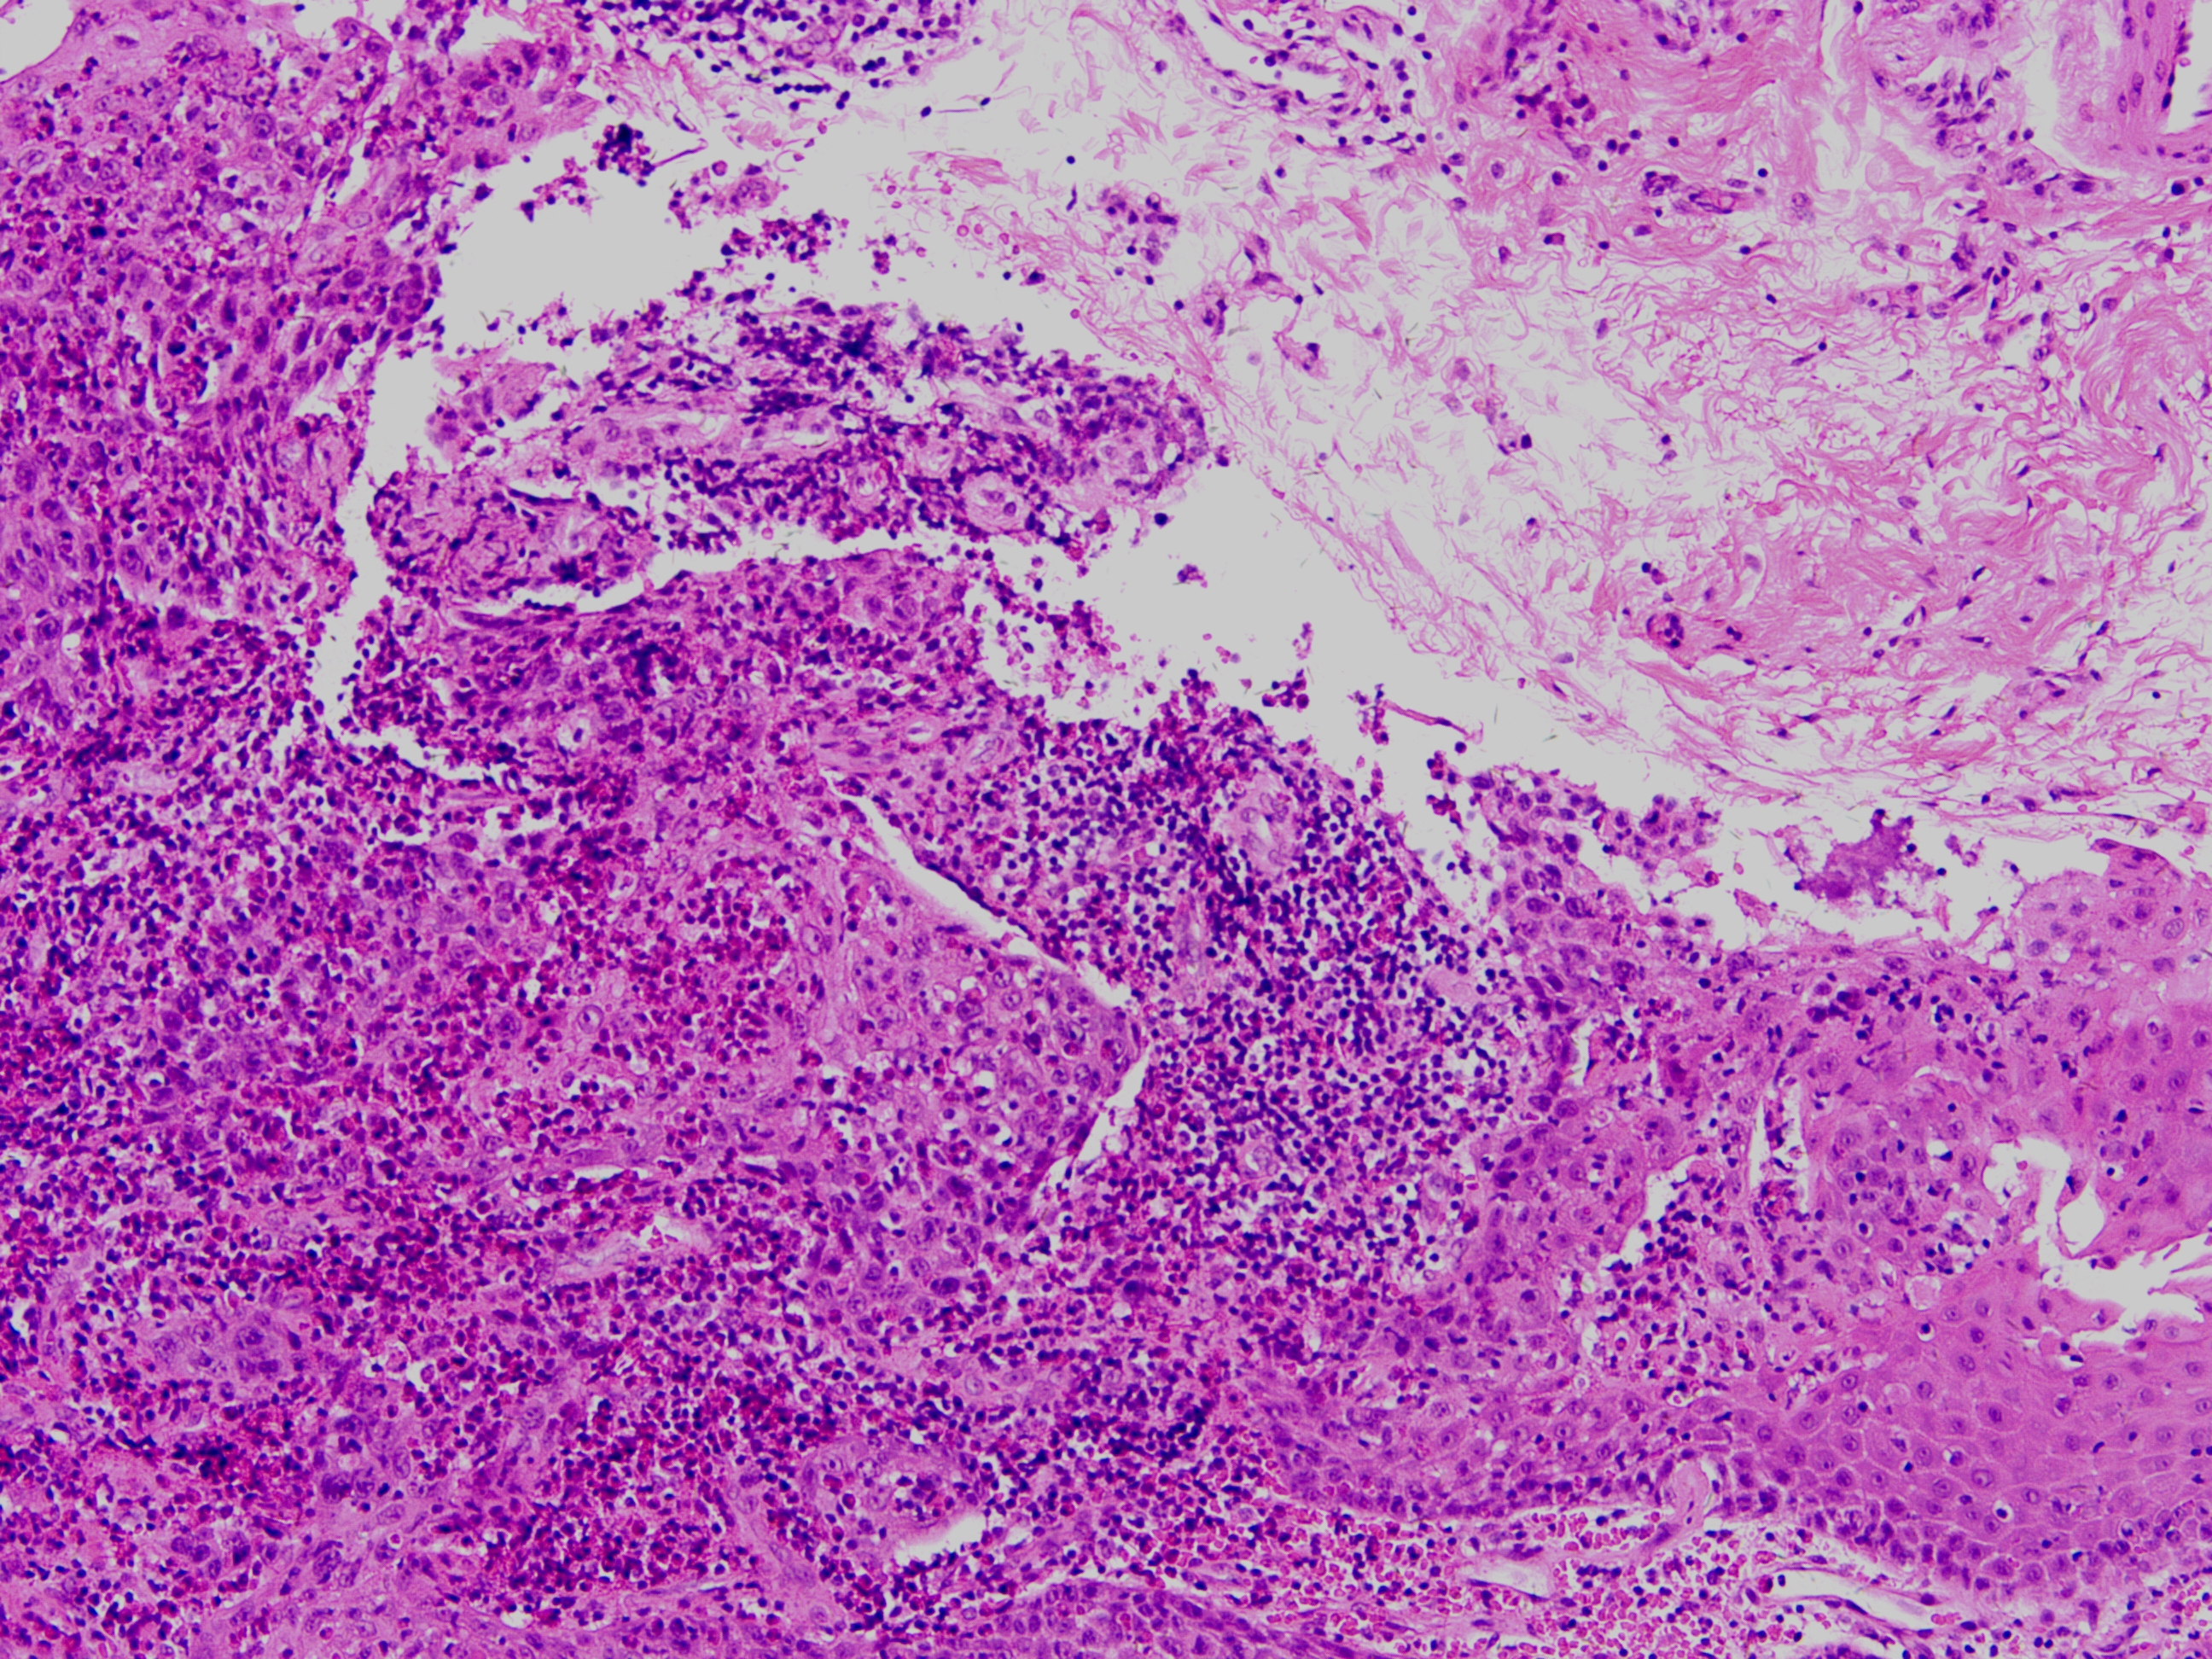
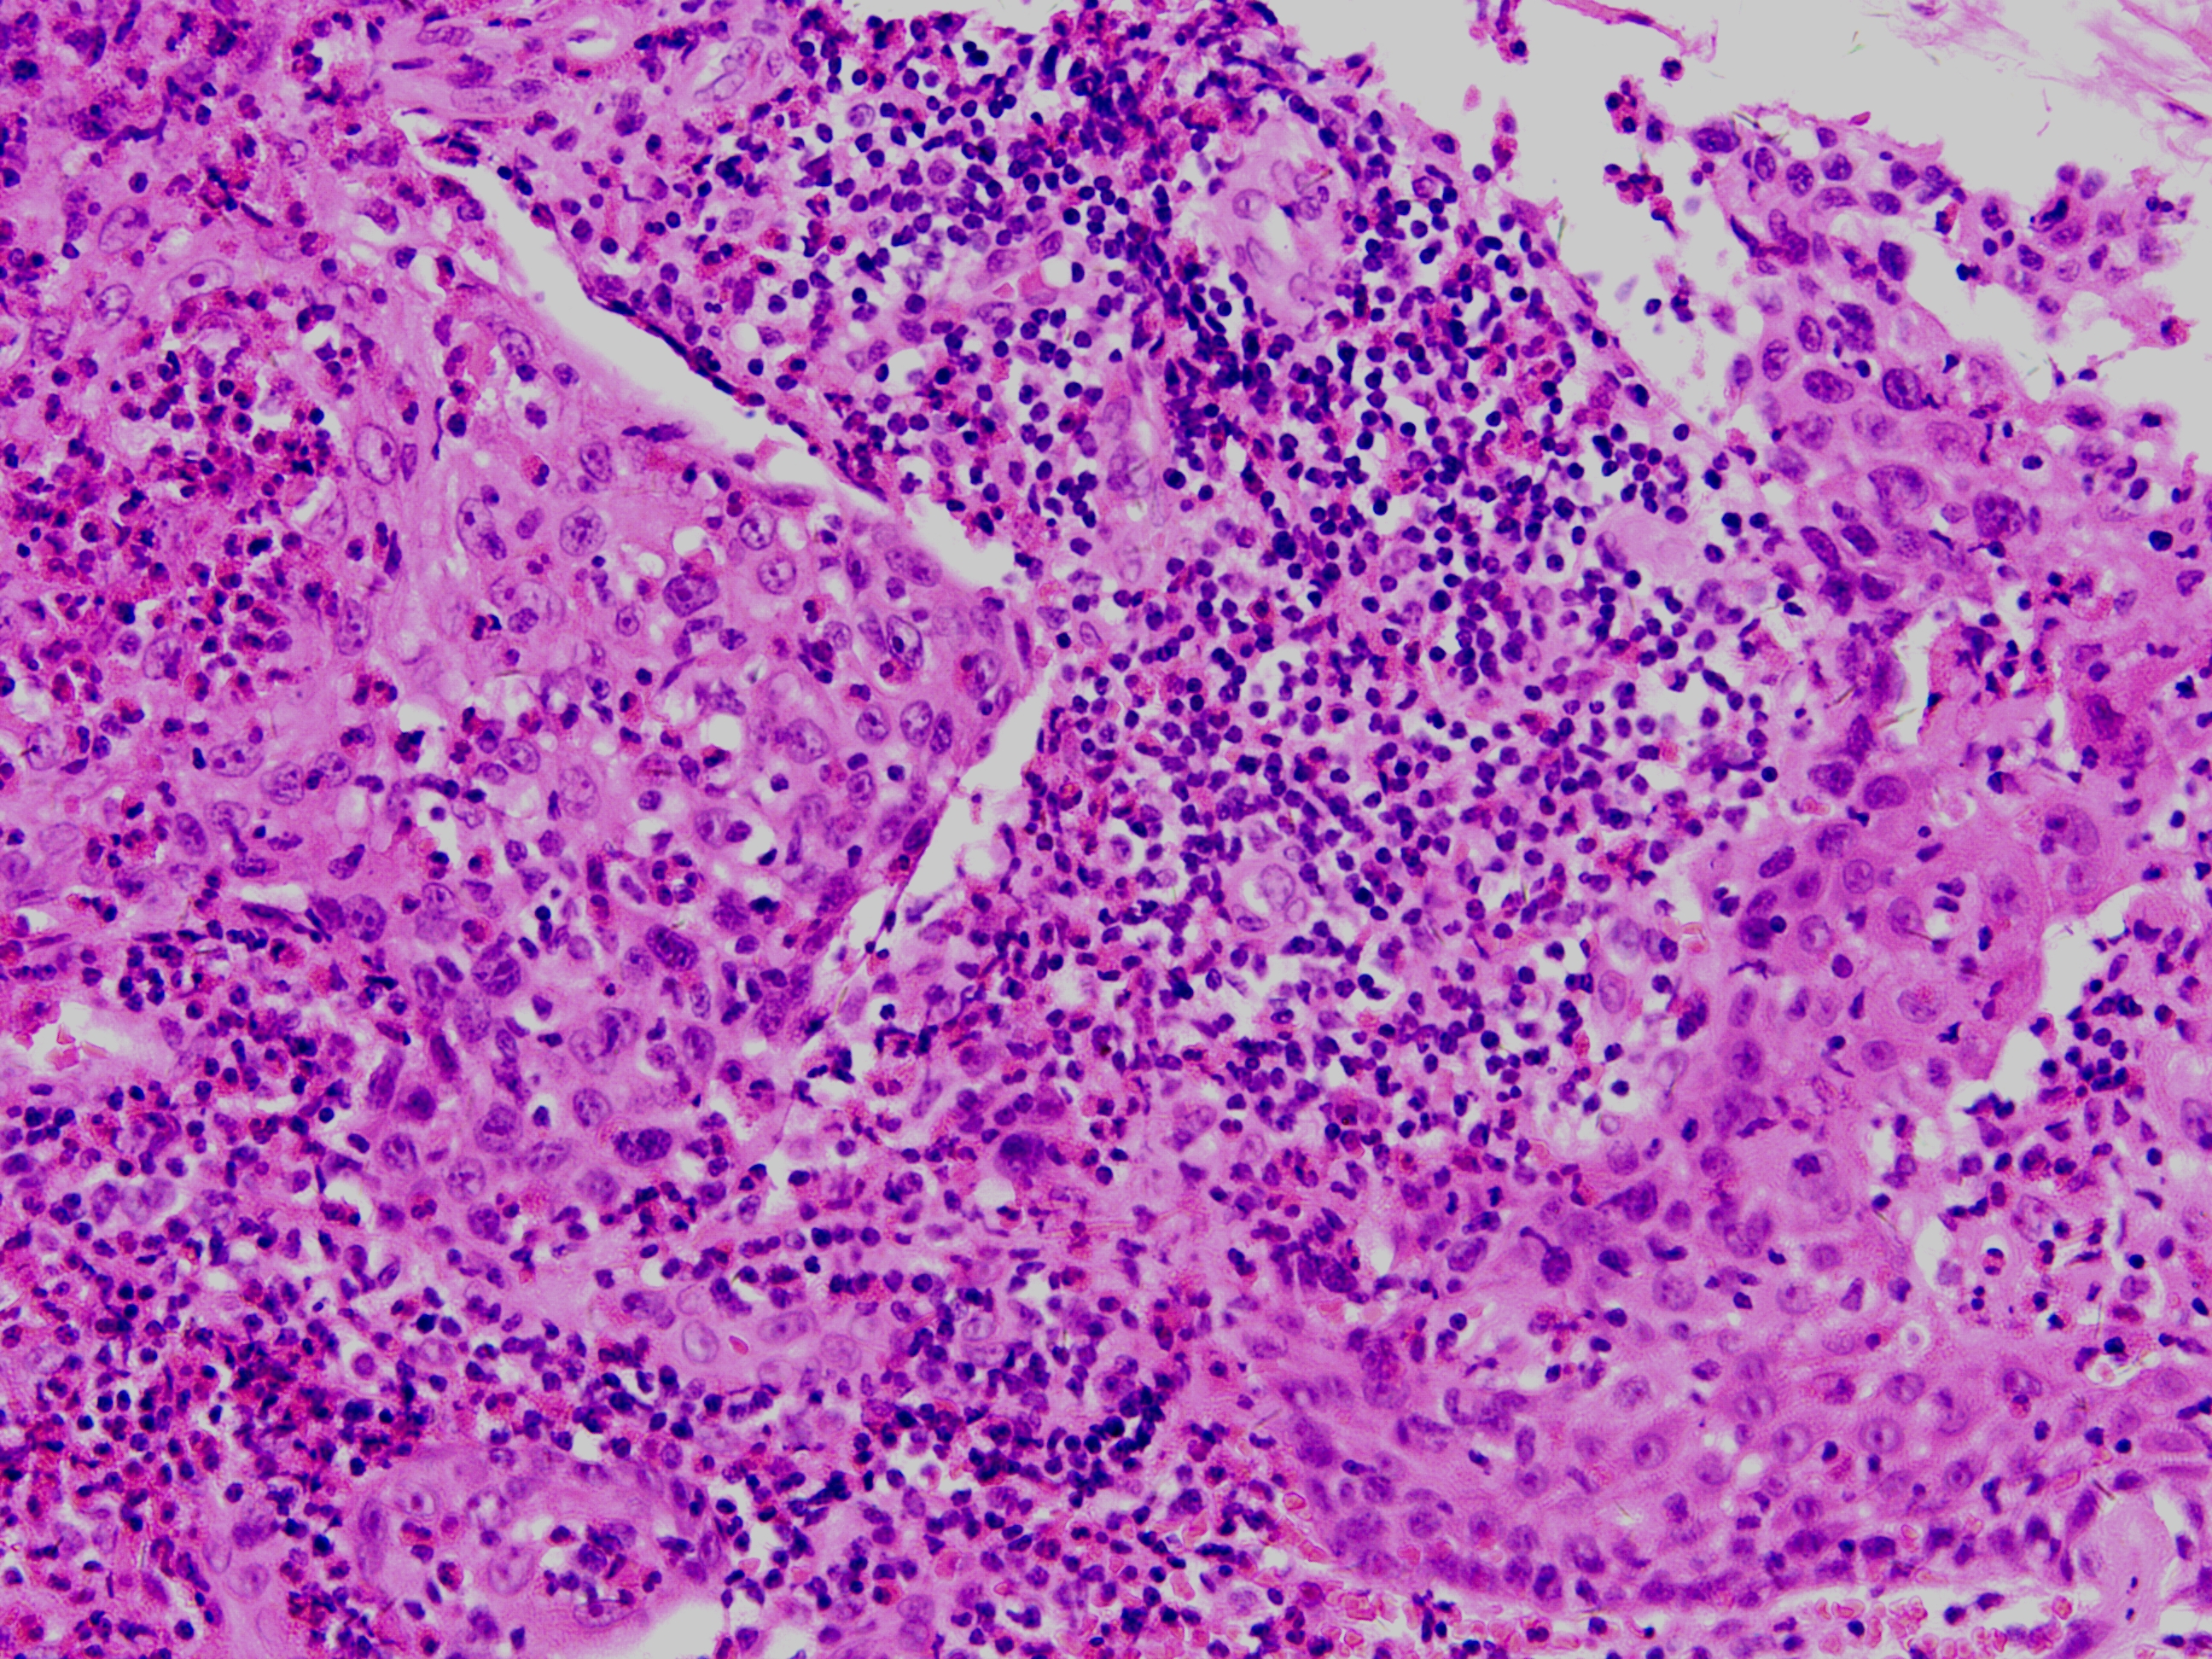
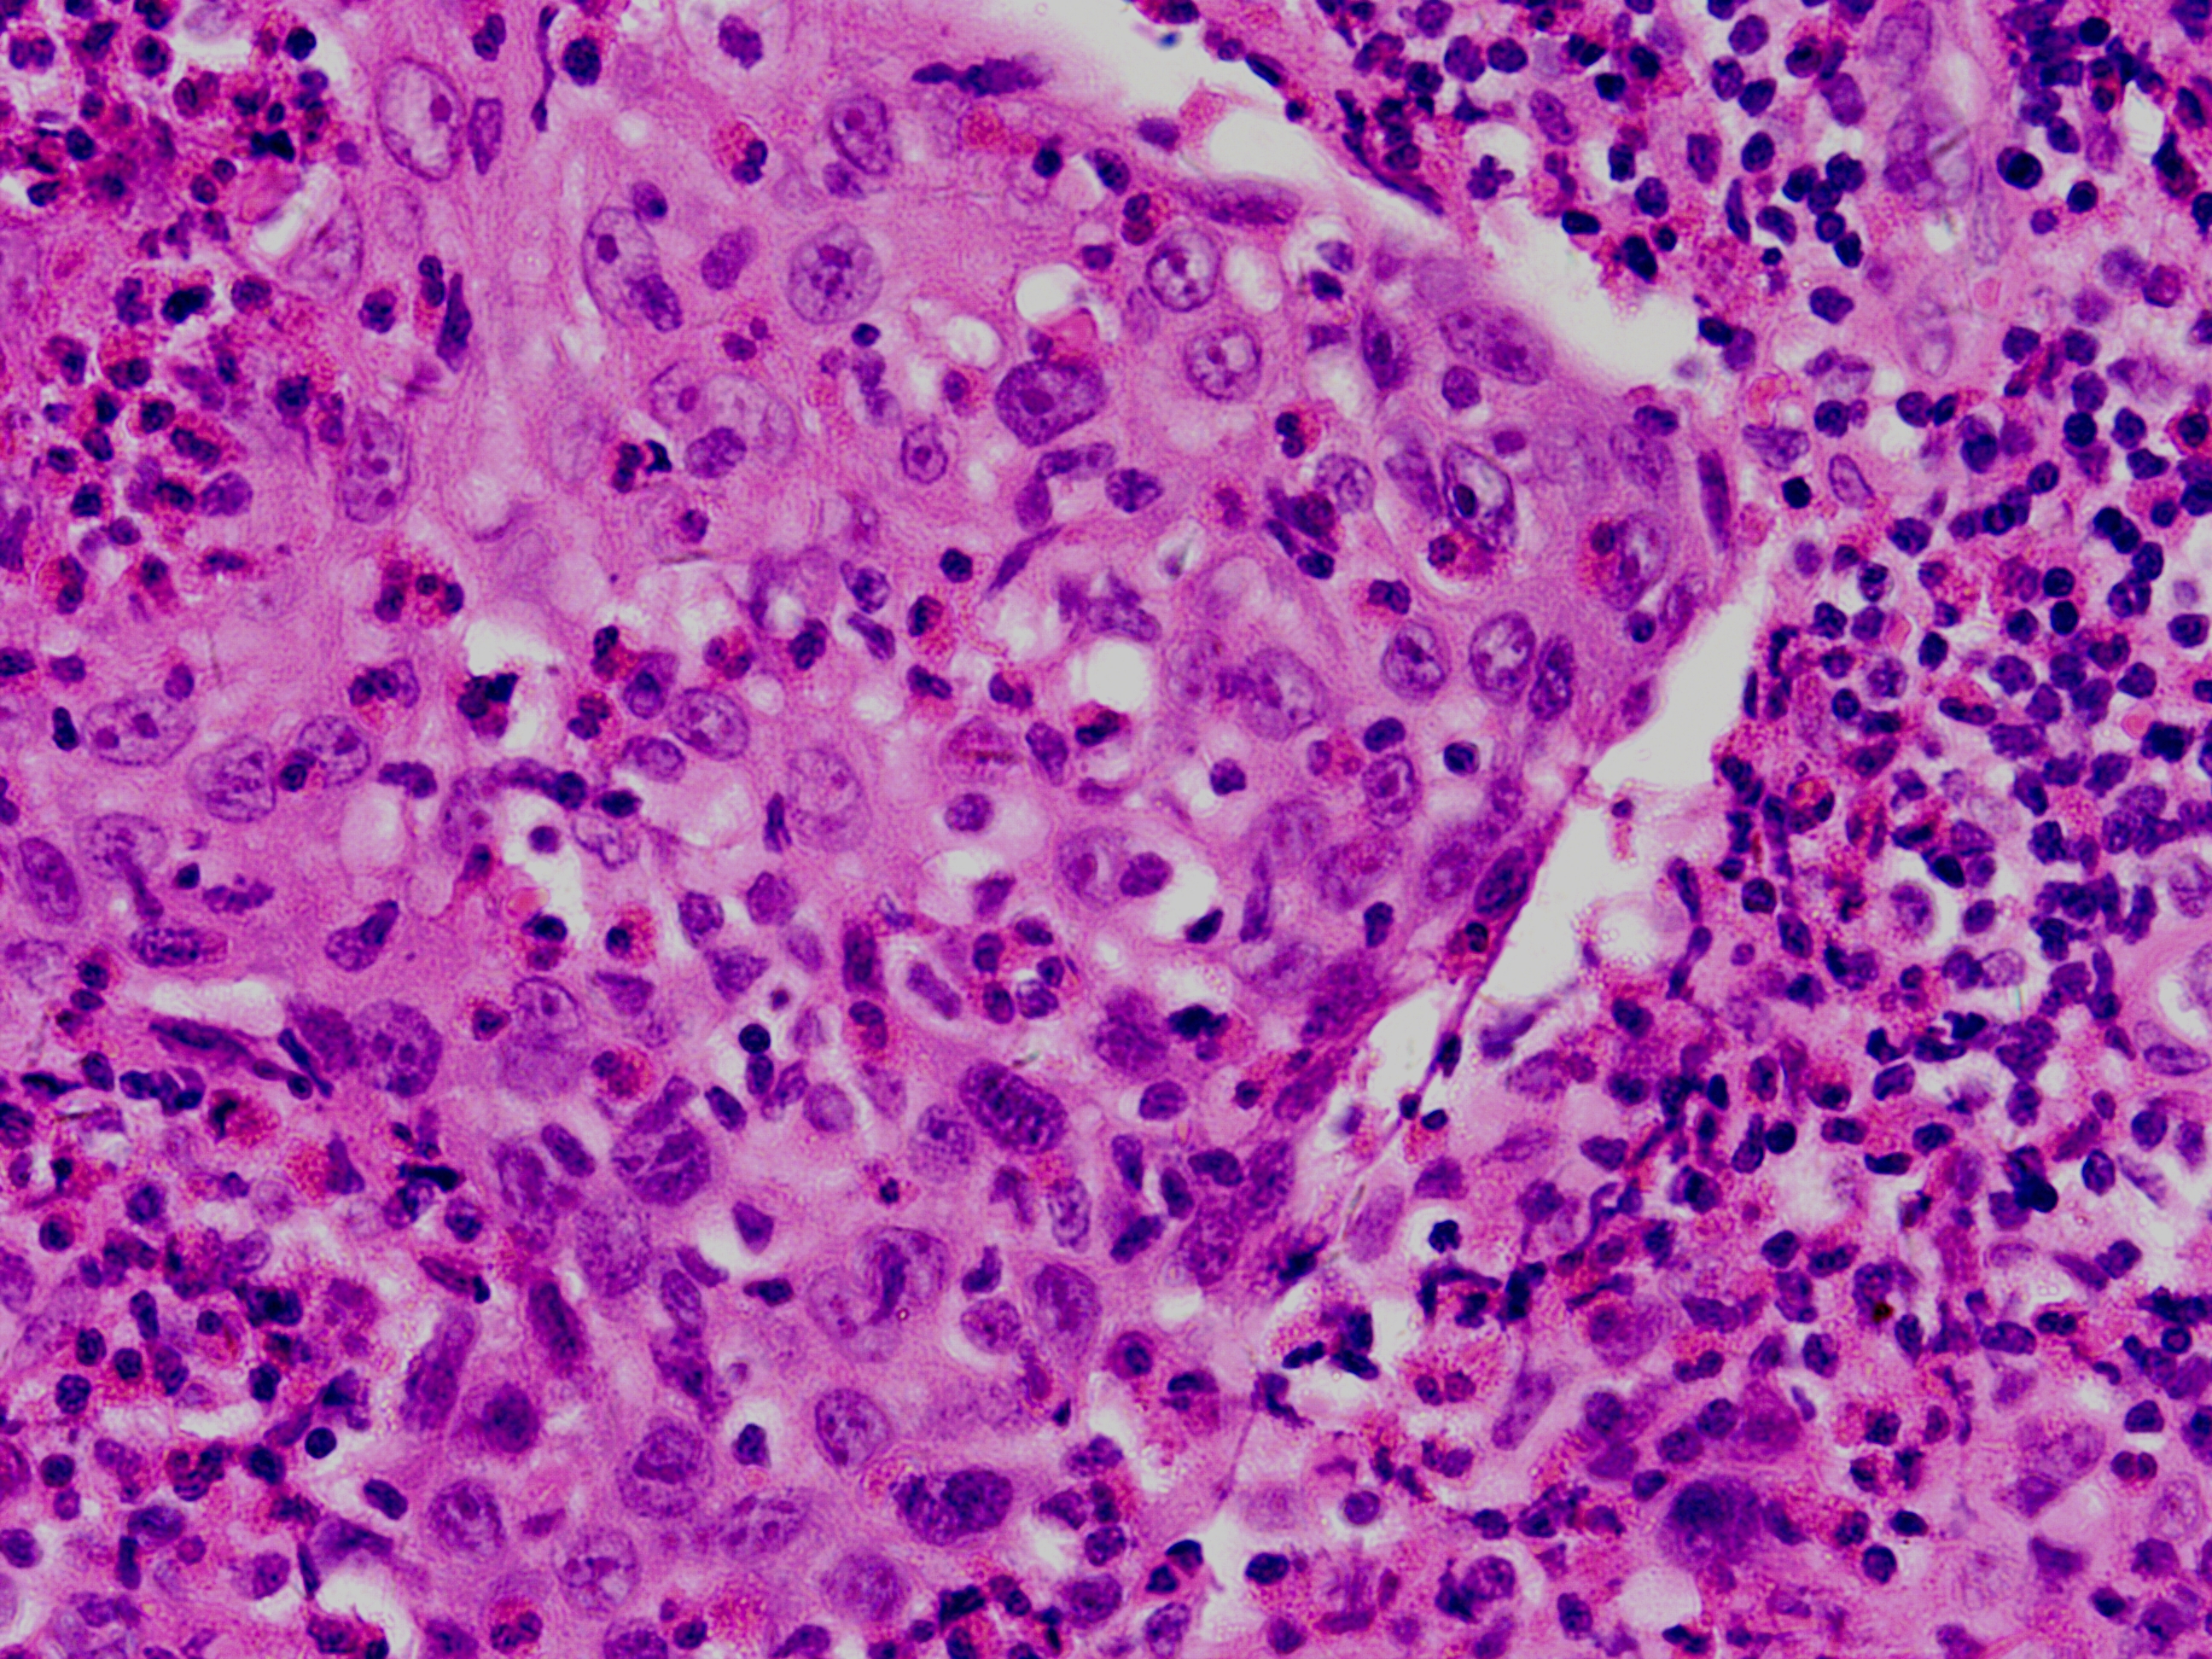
Histology of a lesion of the buccal mucosa (H&E). The pathologist photographed the tumor.
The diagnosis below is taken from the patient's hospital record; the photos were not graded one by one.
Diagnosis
Well differentiated squamous cell carcinoma of the buccal mucosa.